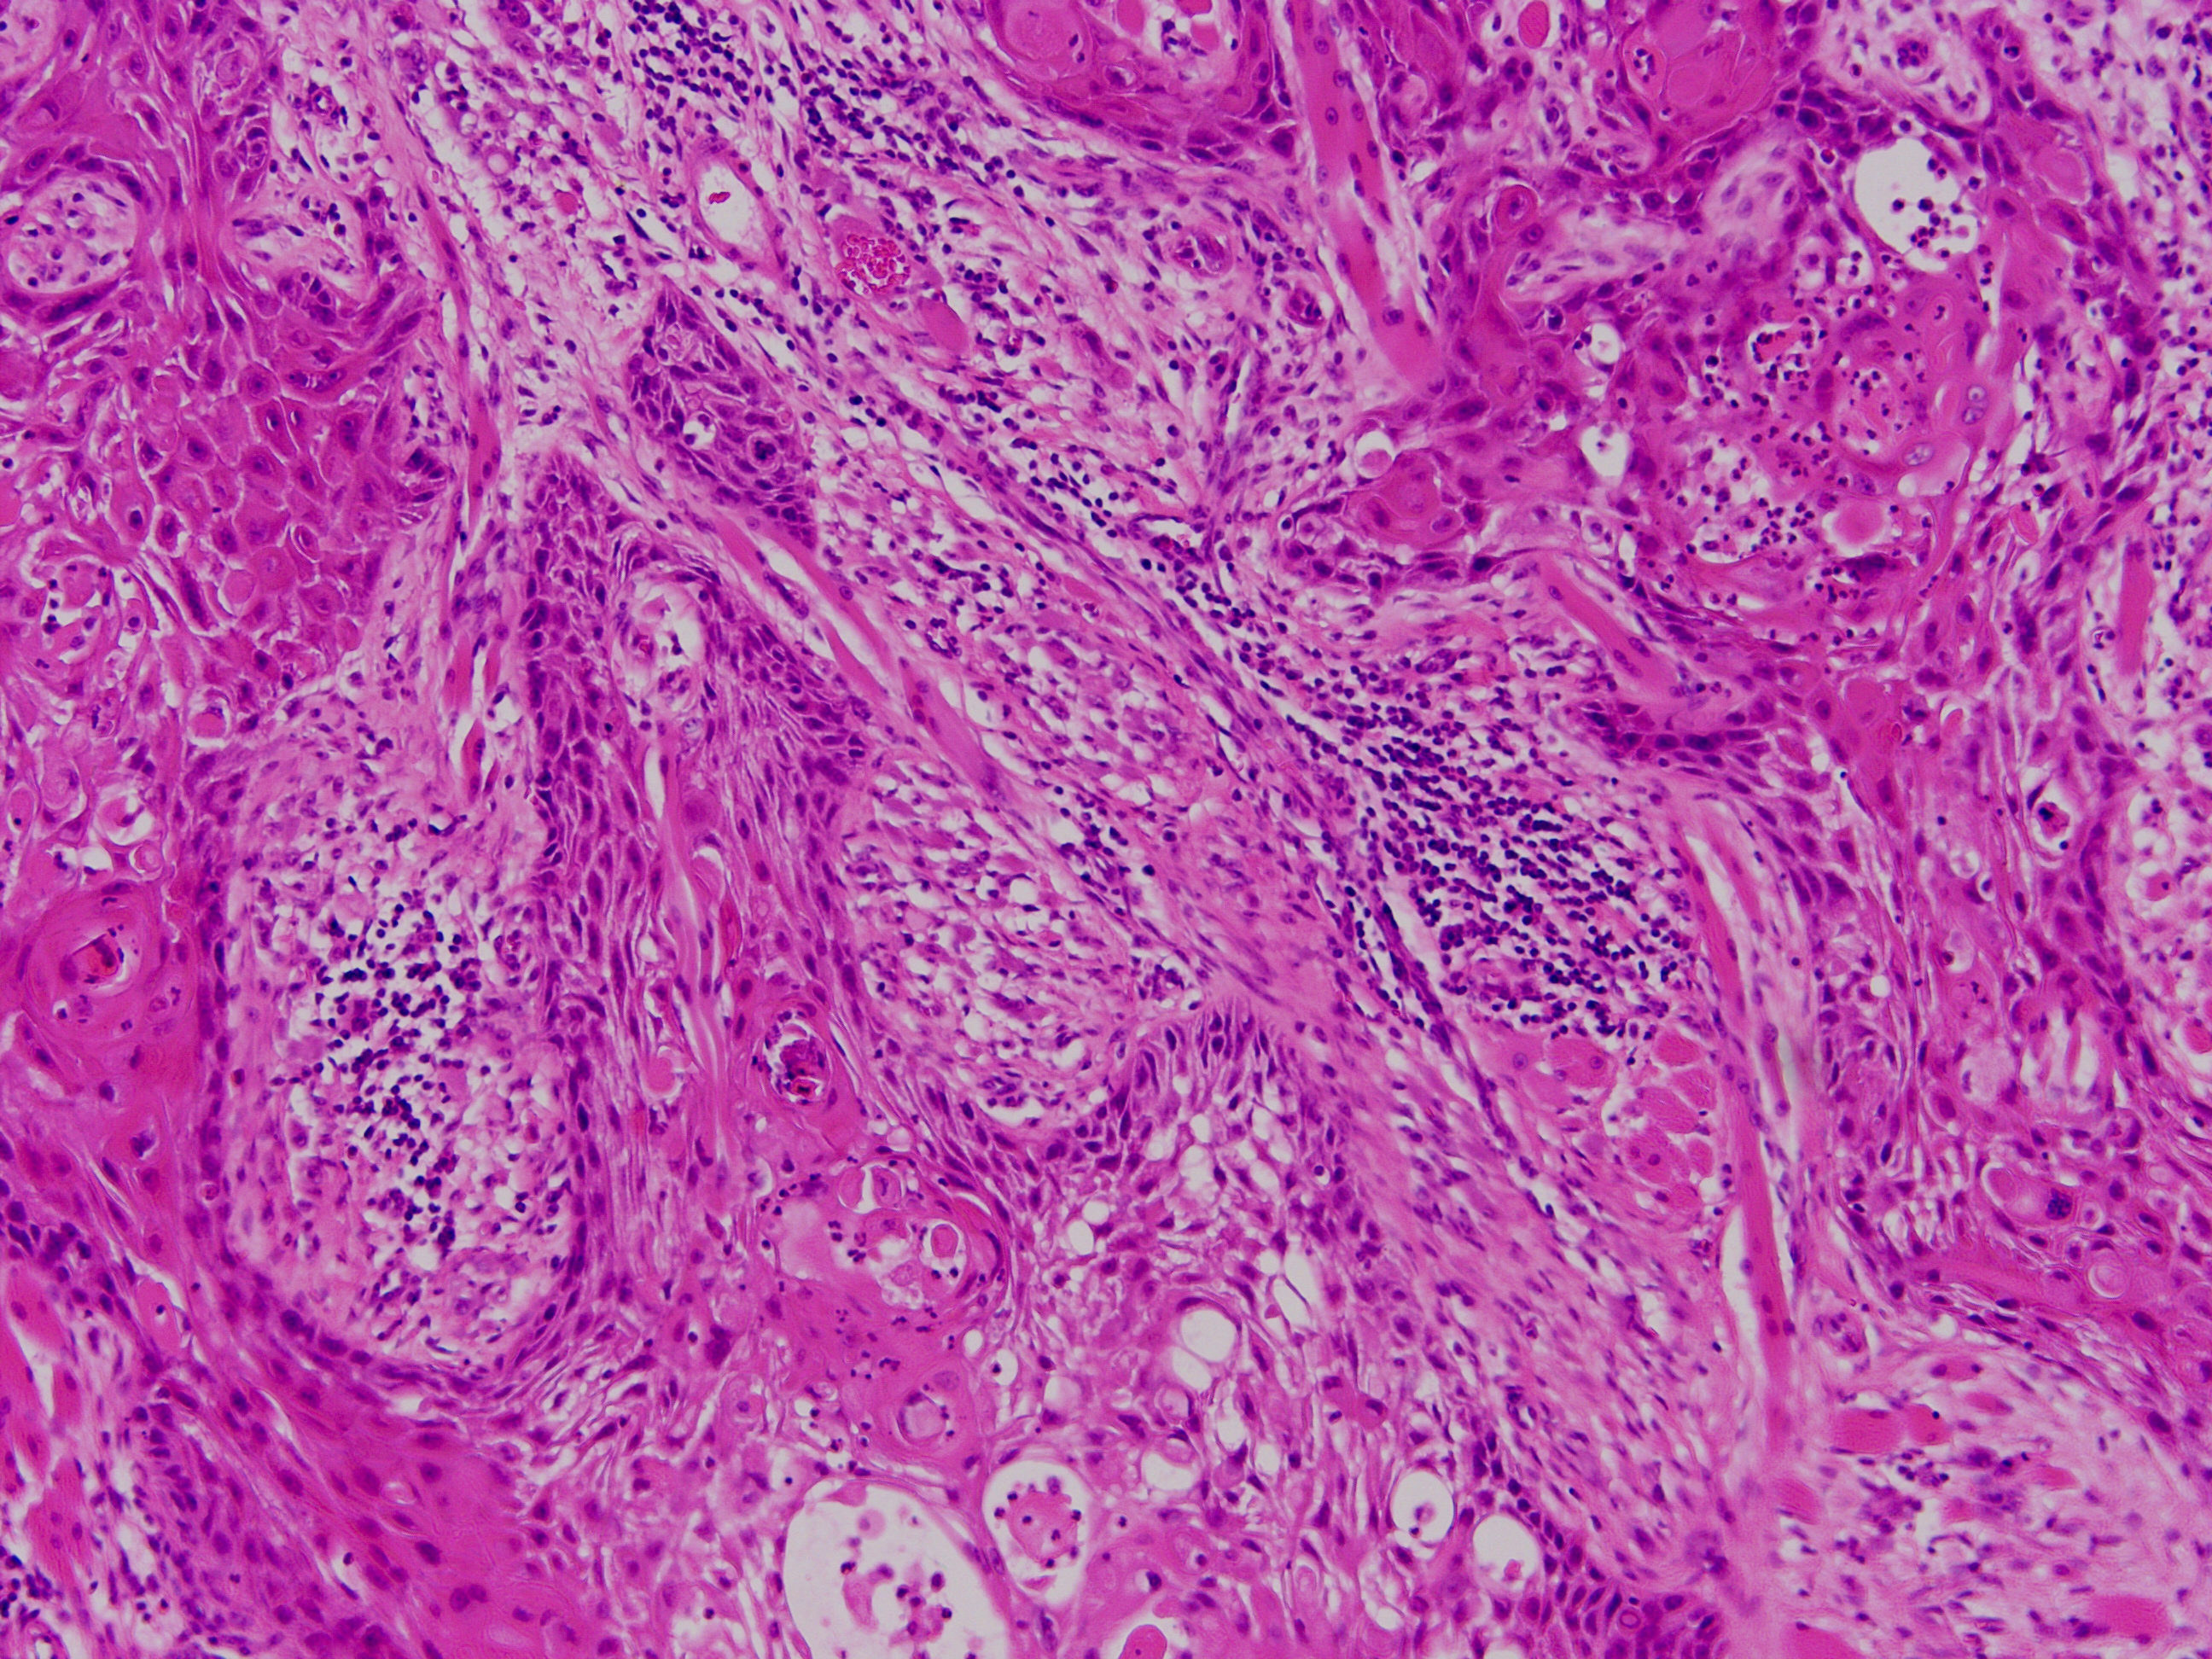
Above: 10× objective.
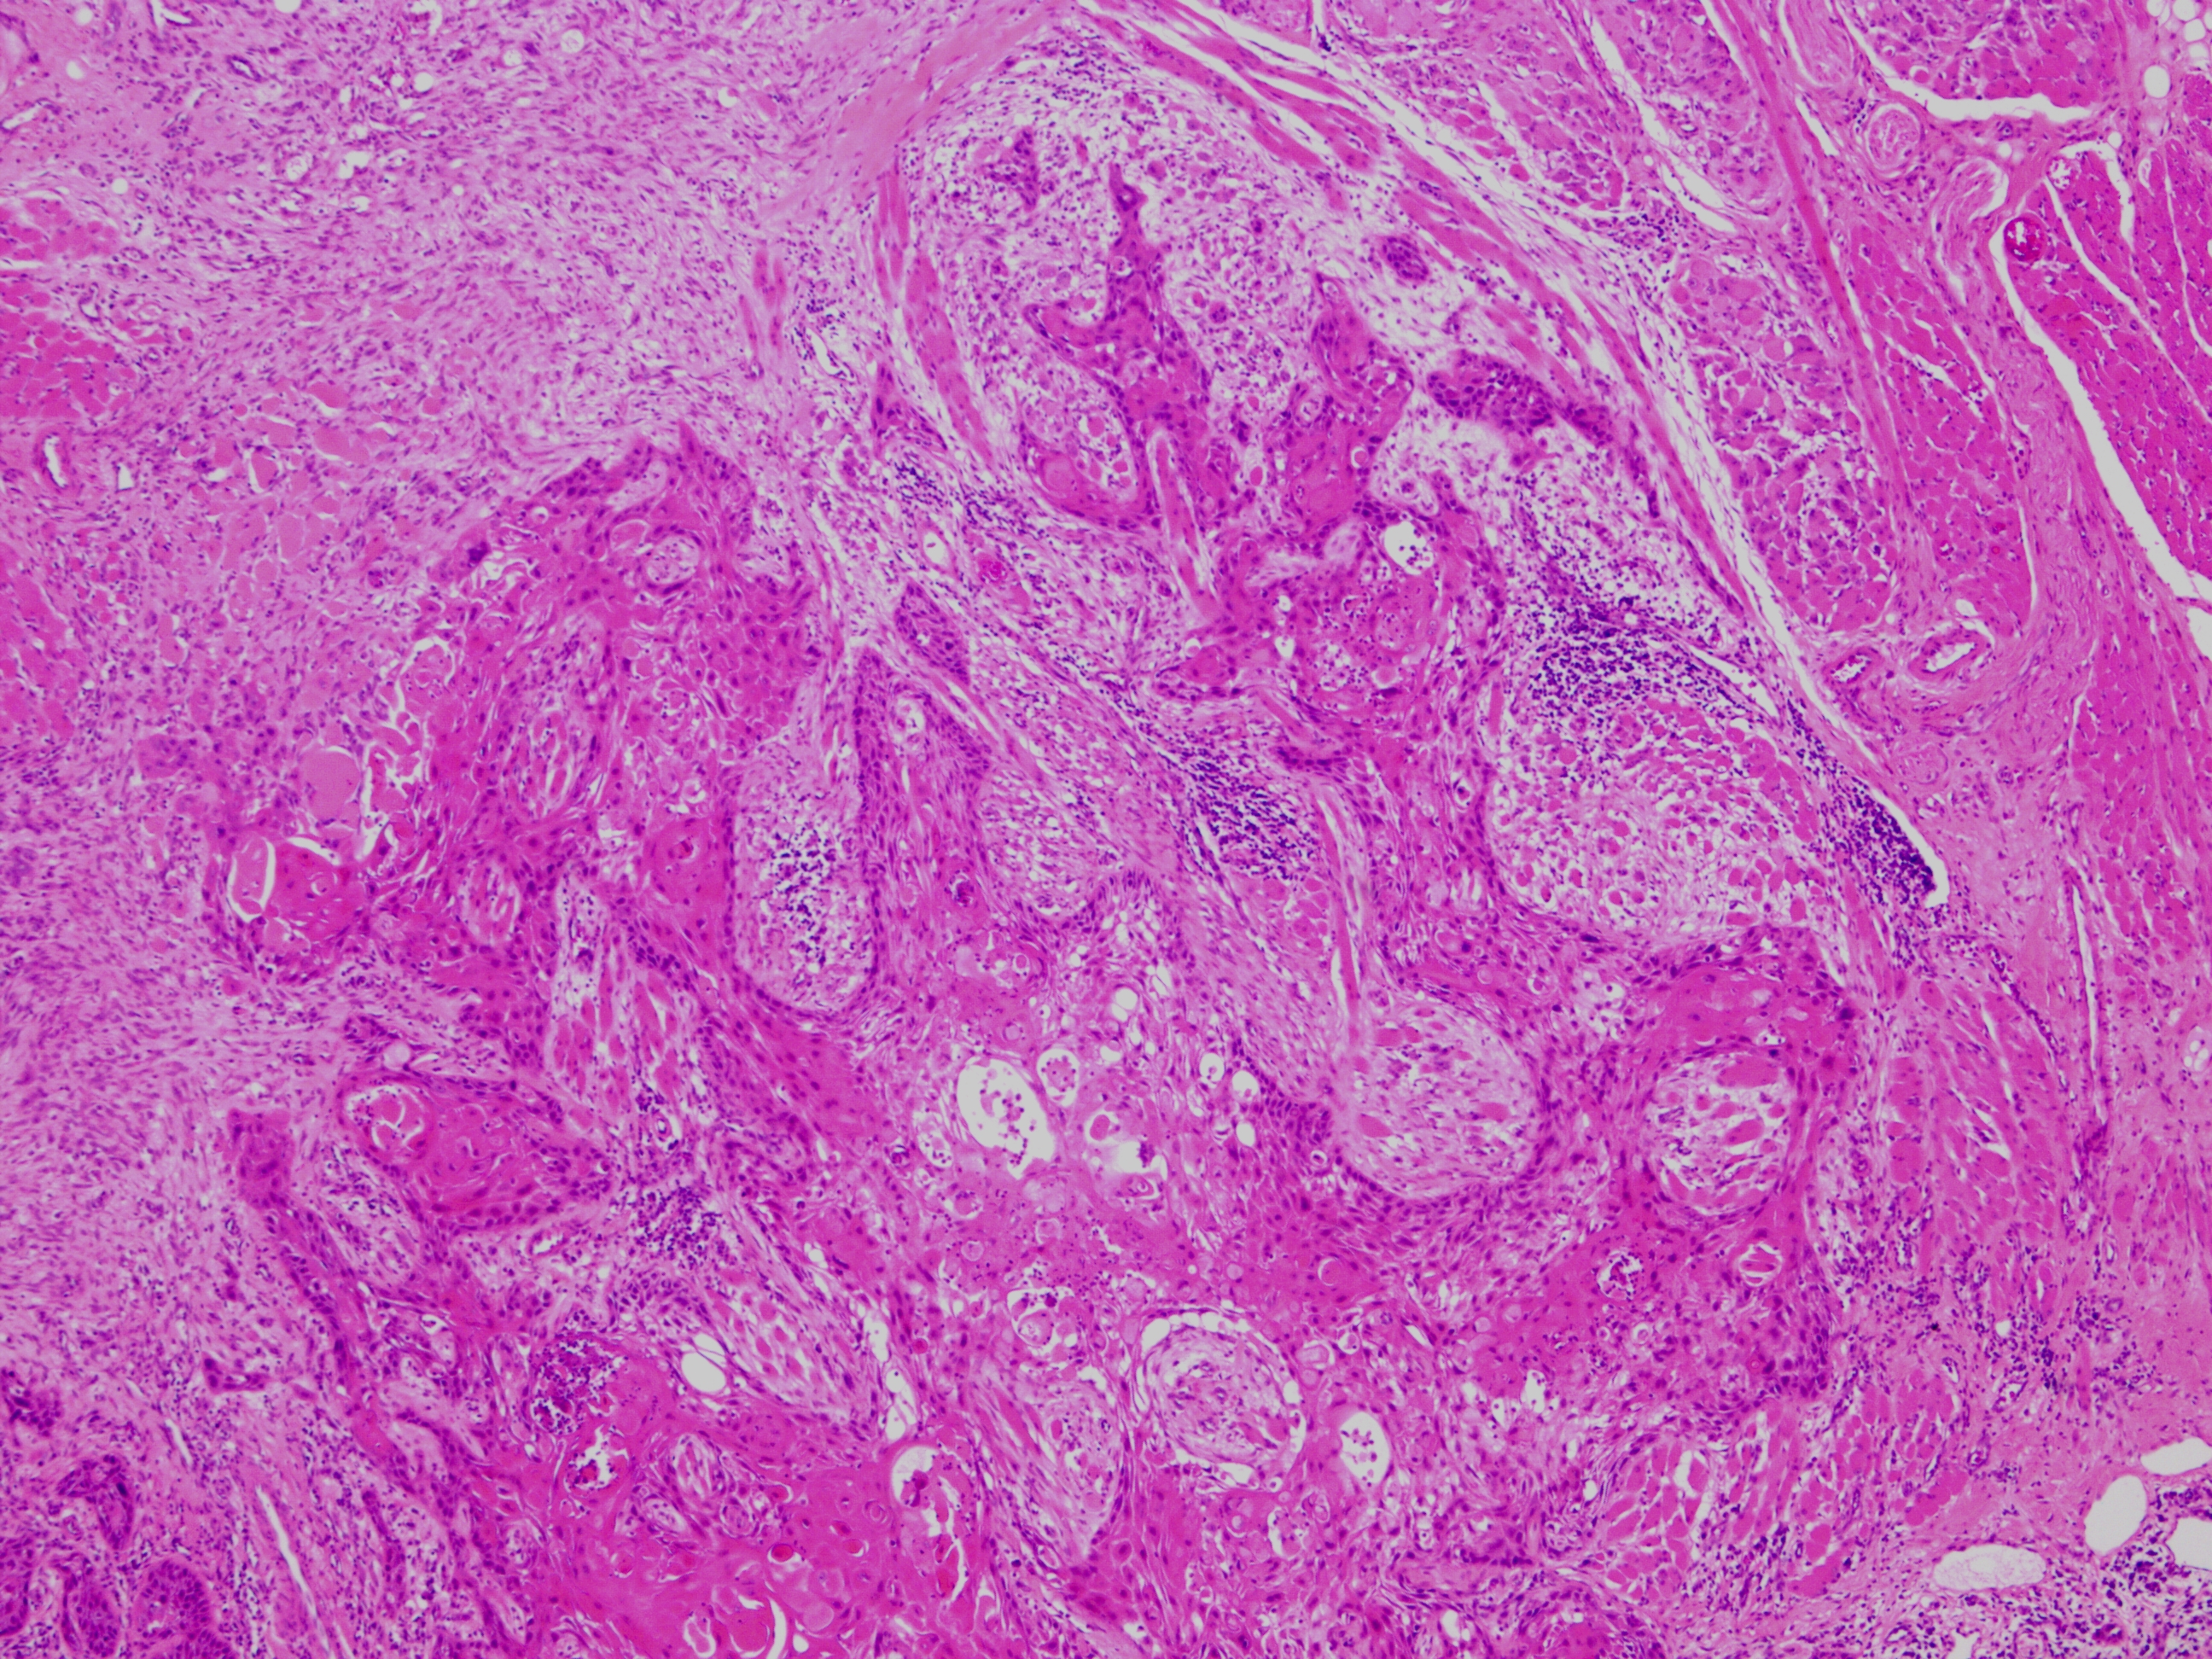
Above: 4× objective.
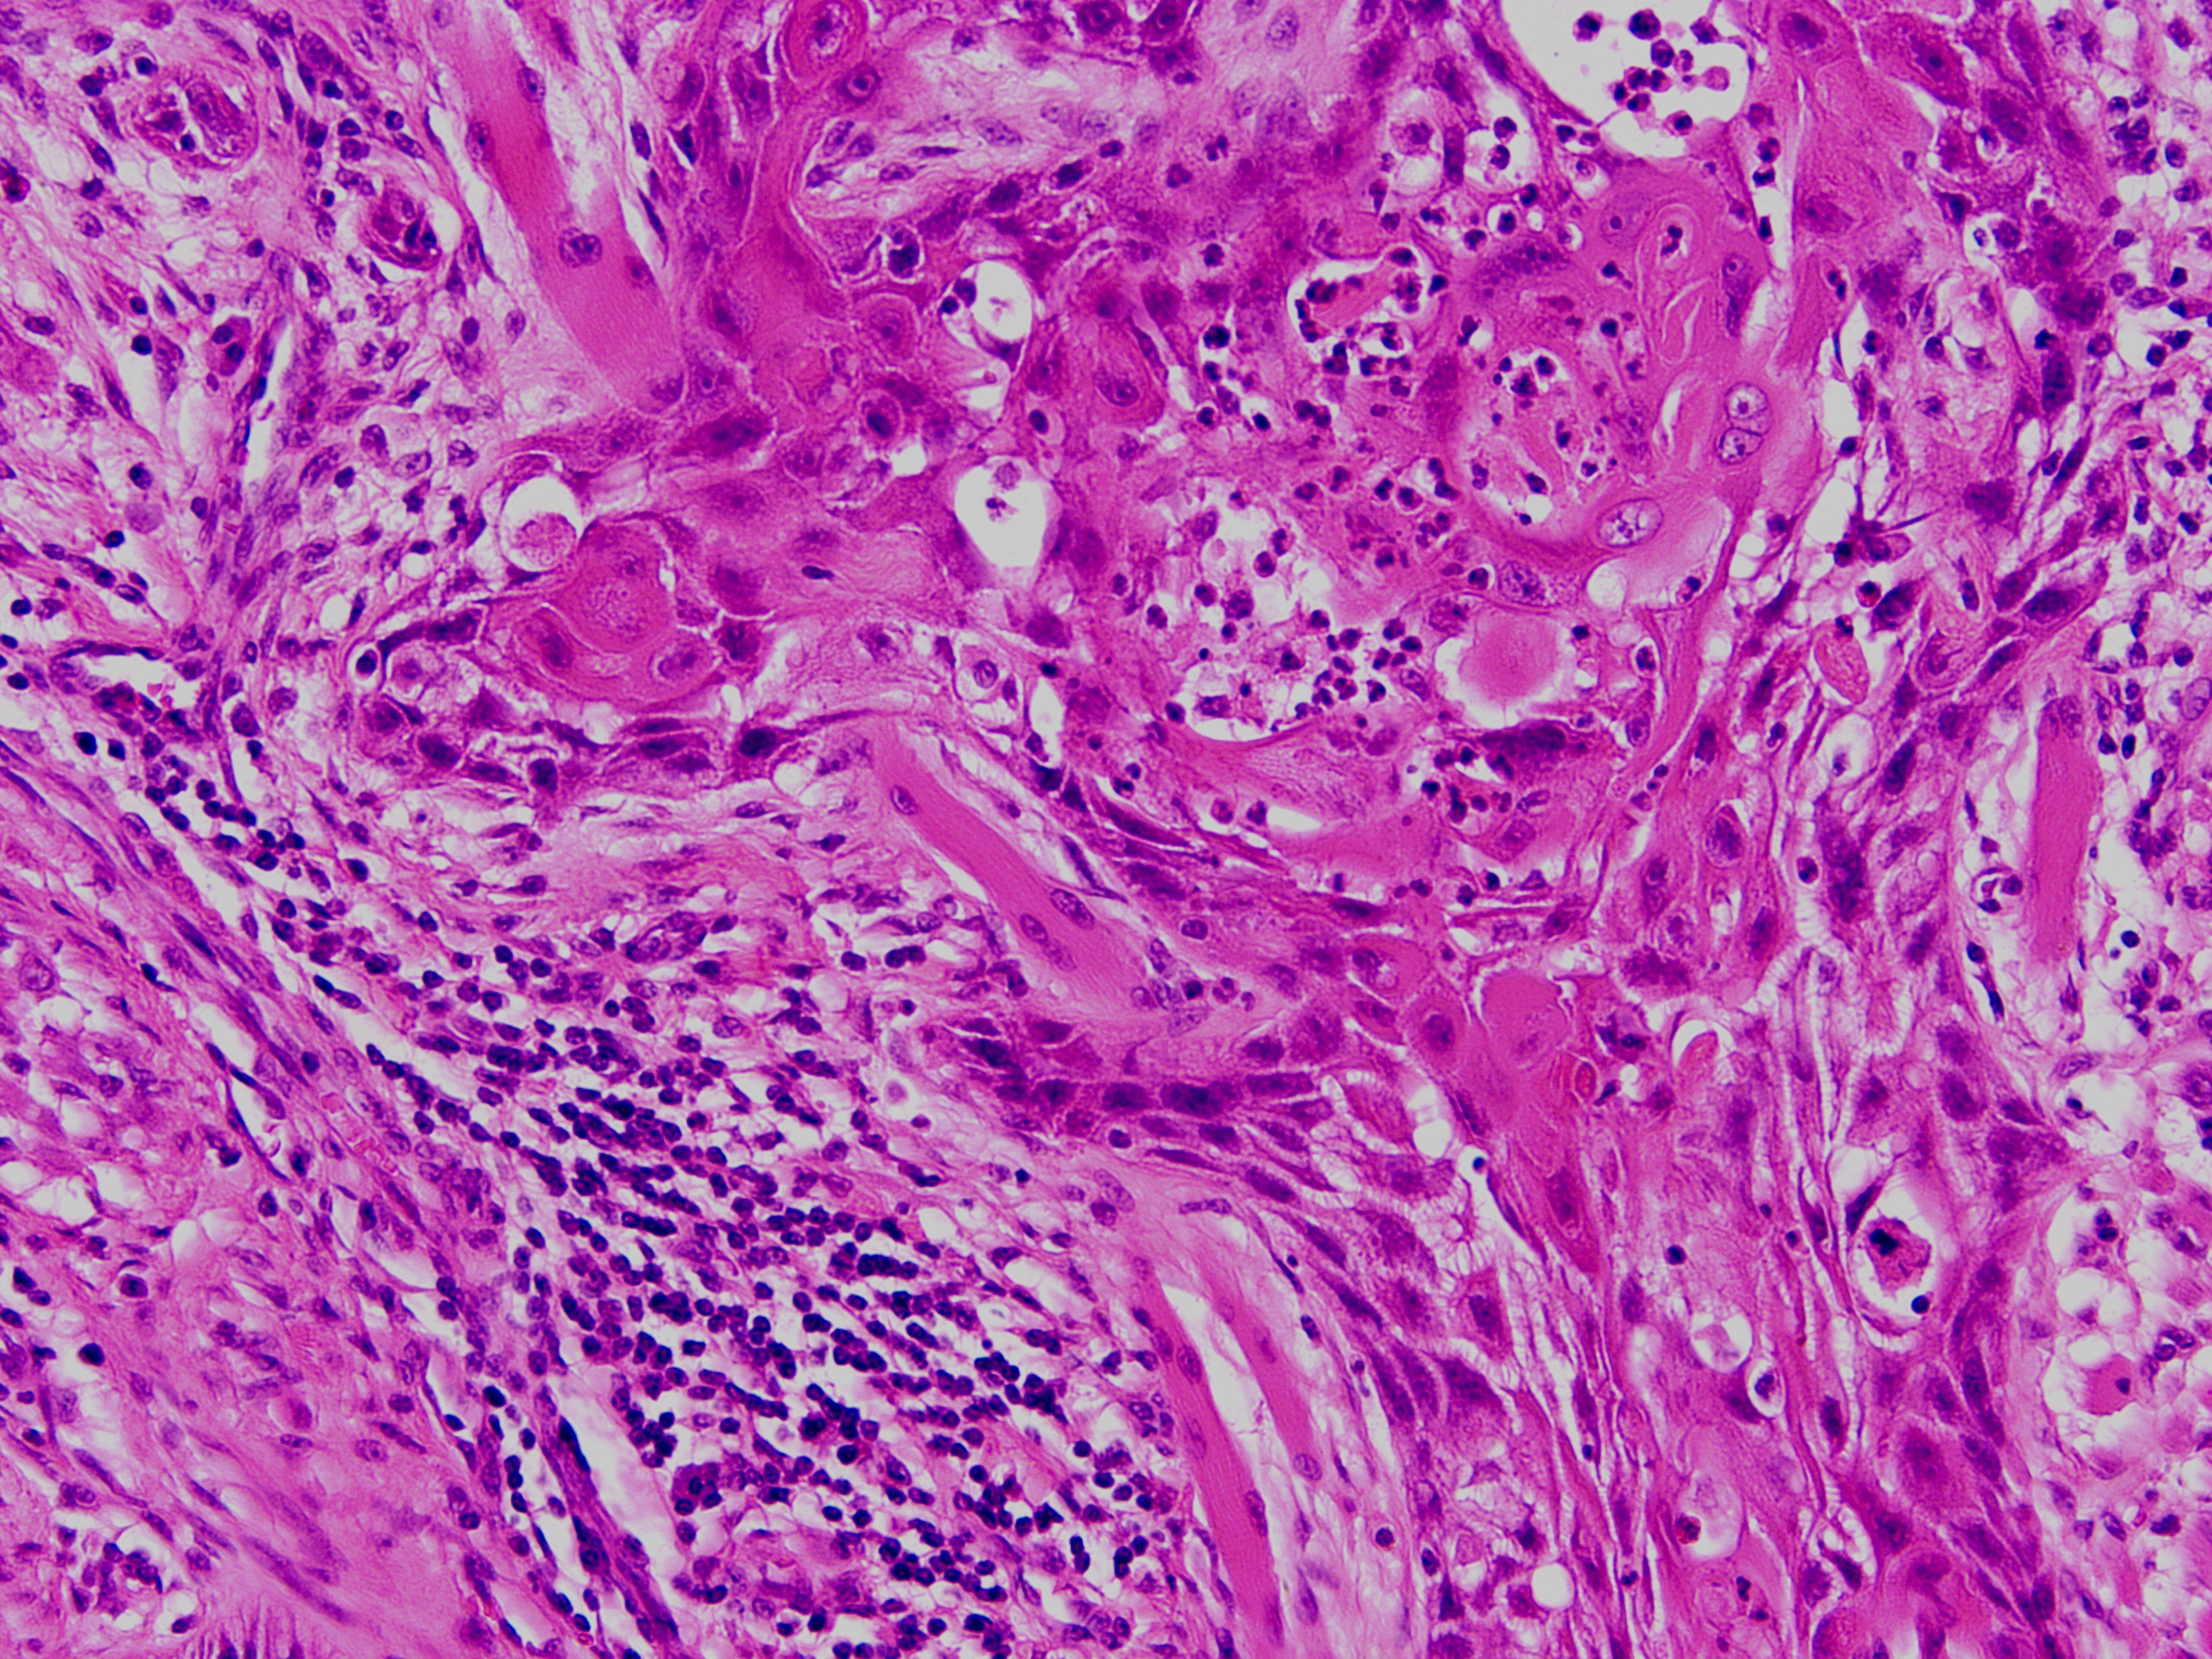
Above: 20× objective.
Paraffin section from the tongue, H&E: three microscope photos from the tumor core.
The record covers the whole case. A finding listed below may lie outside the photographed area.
{"diagnosis": "squamous cell carcinoma", "differentiation": "well differentiated", "recorded_in_chart": {"perineural_invasion": false, "vascular_invasion": false, "lymph_node_metastasis": false, "surgical_margin": "clear of tumor"}}